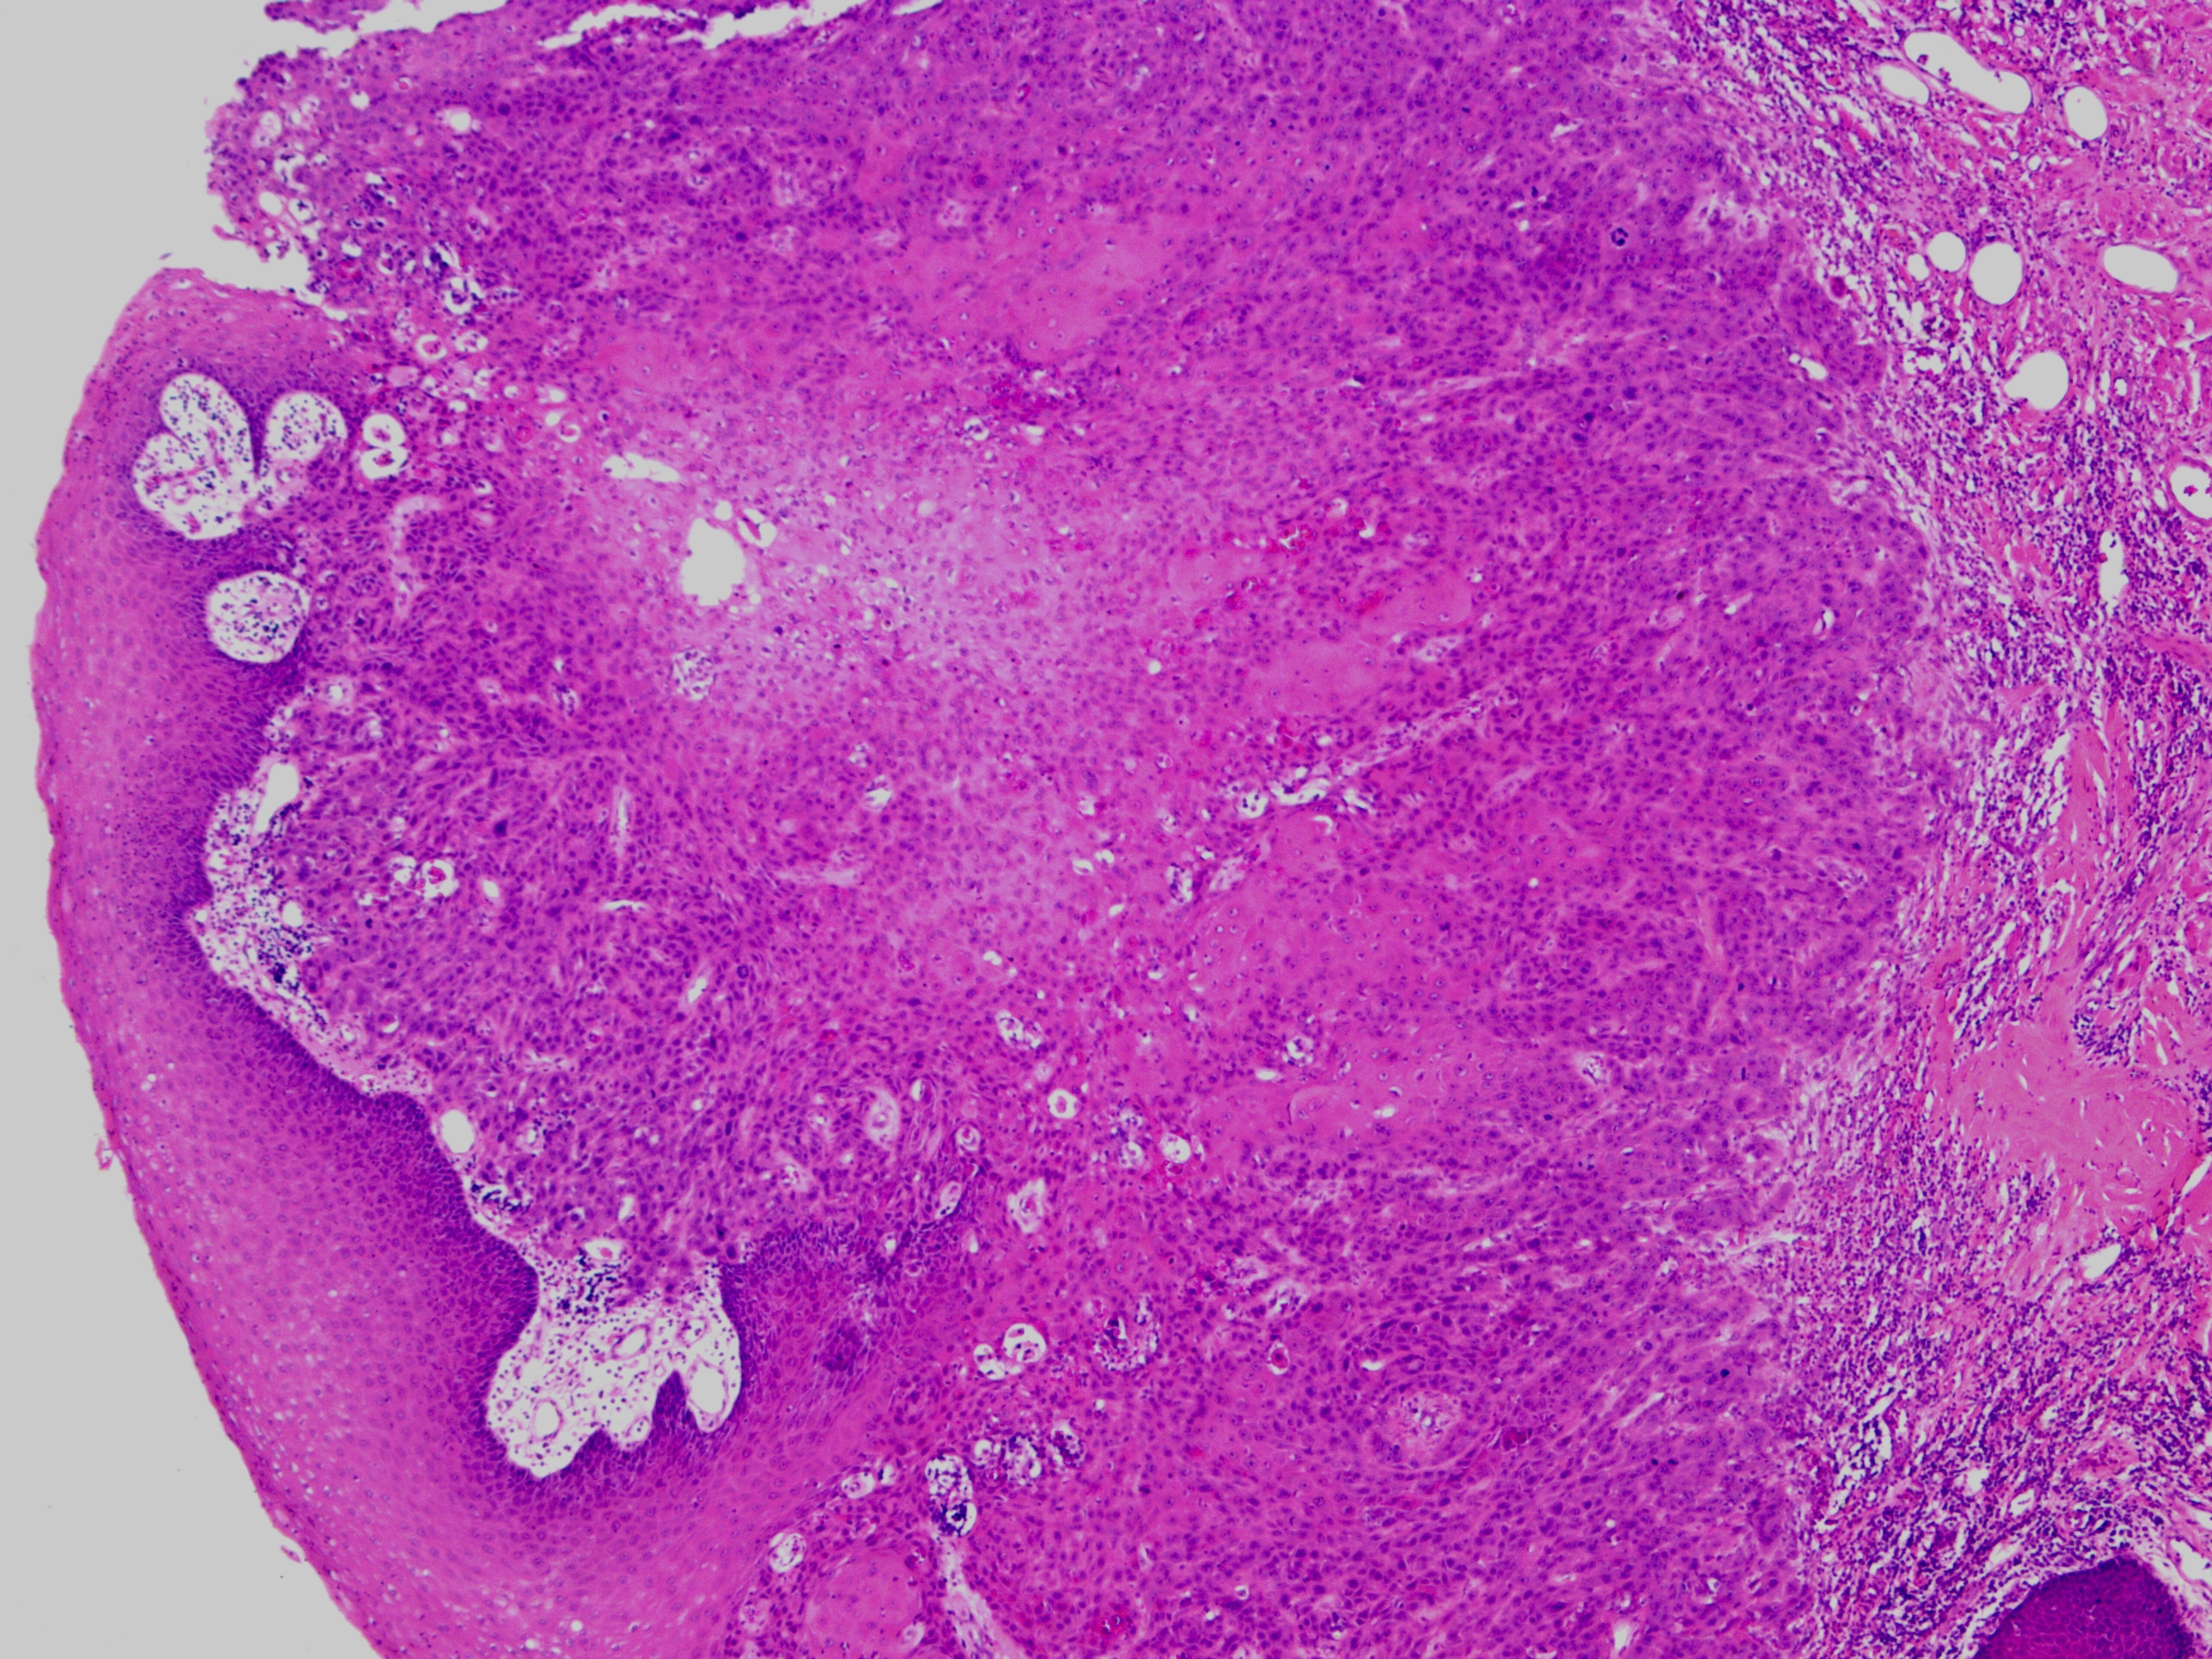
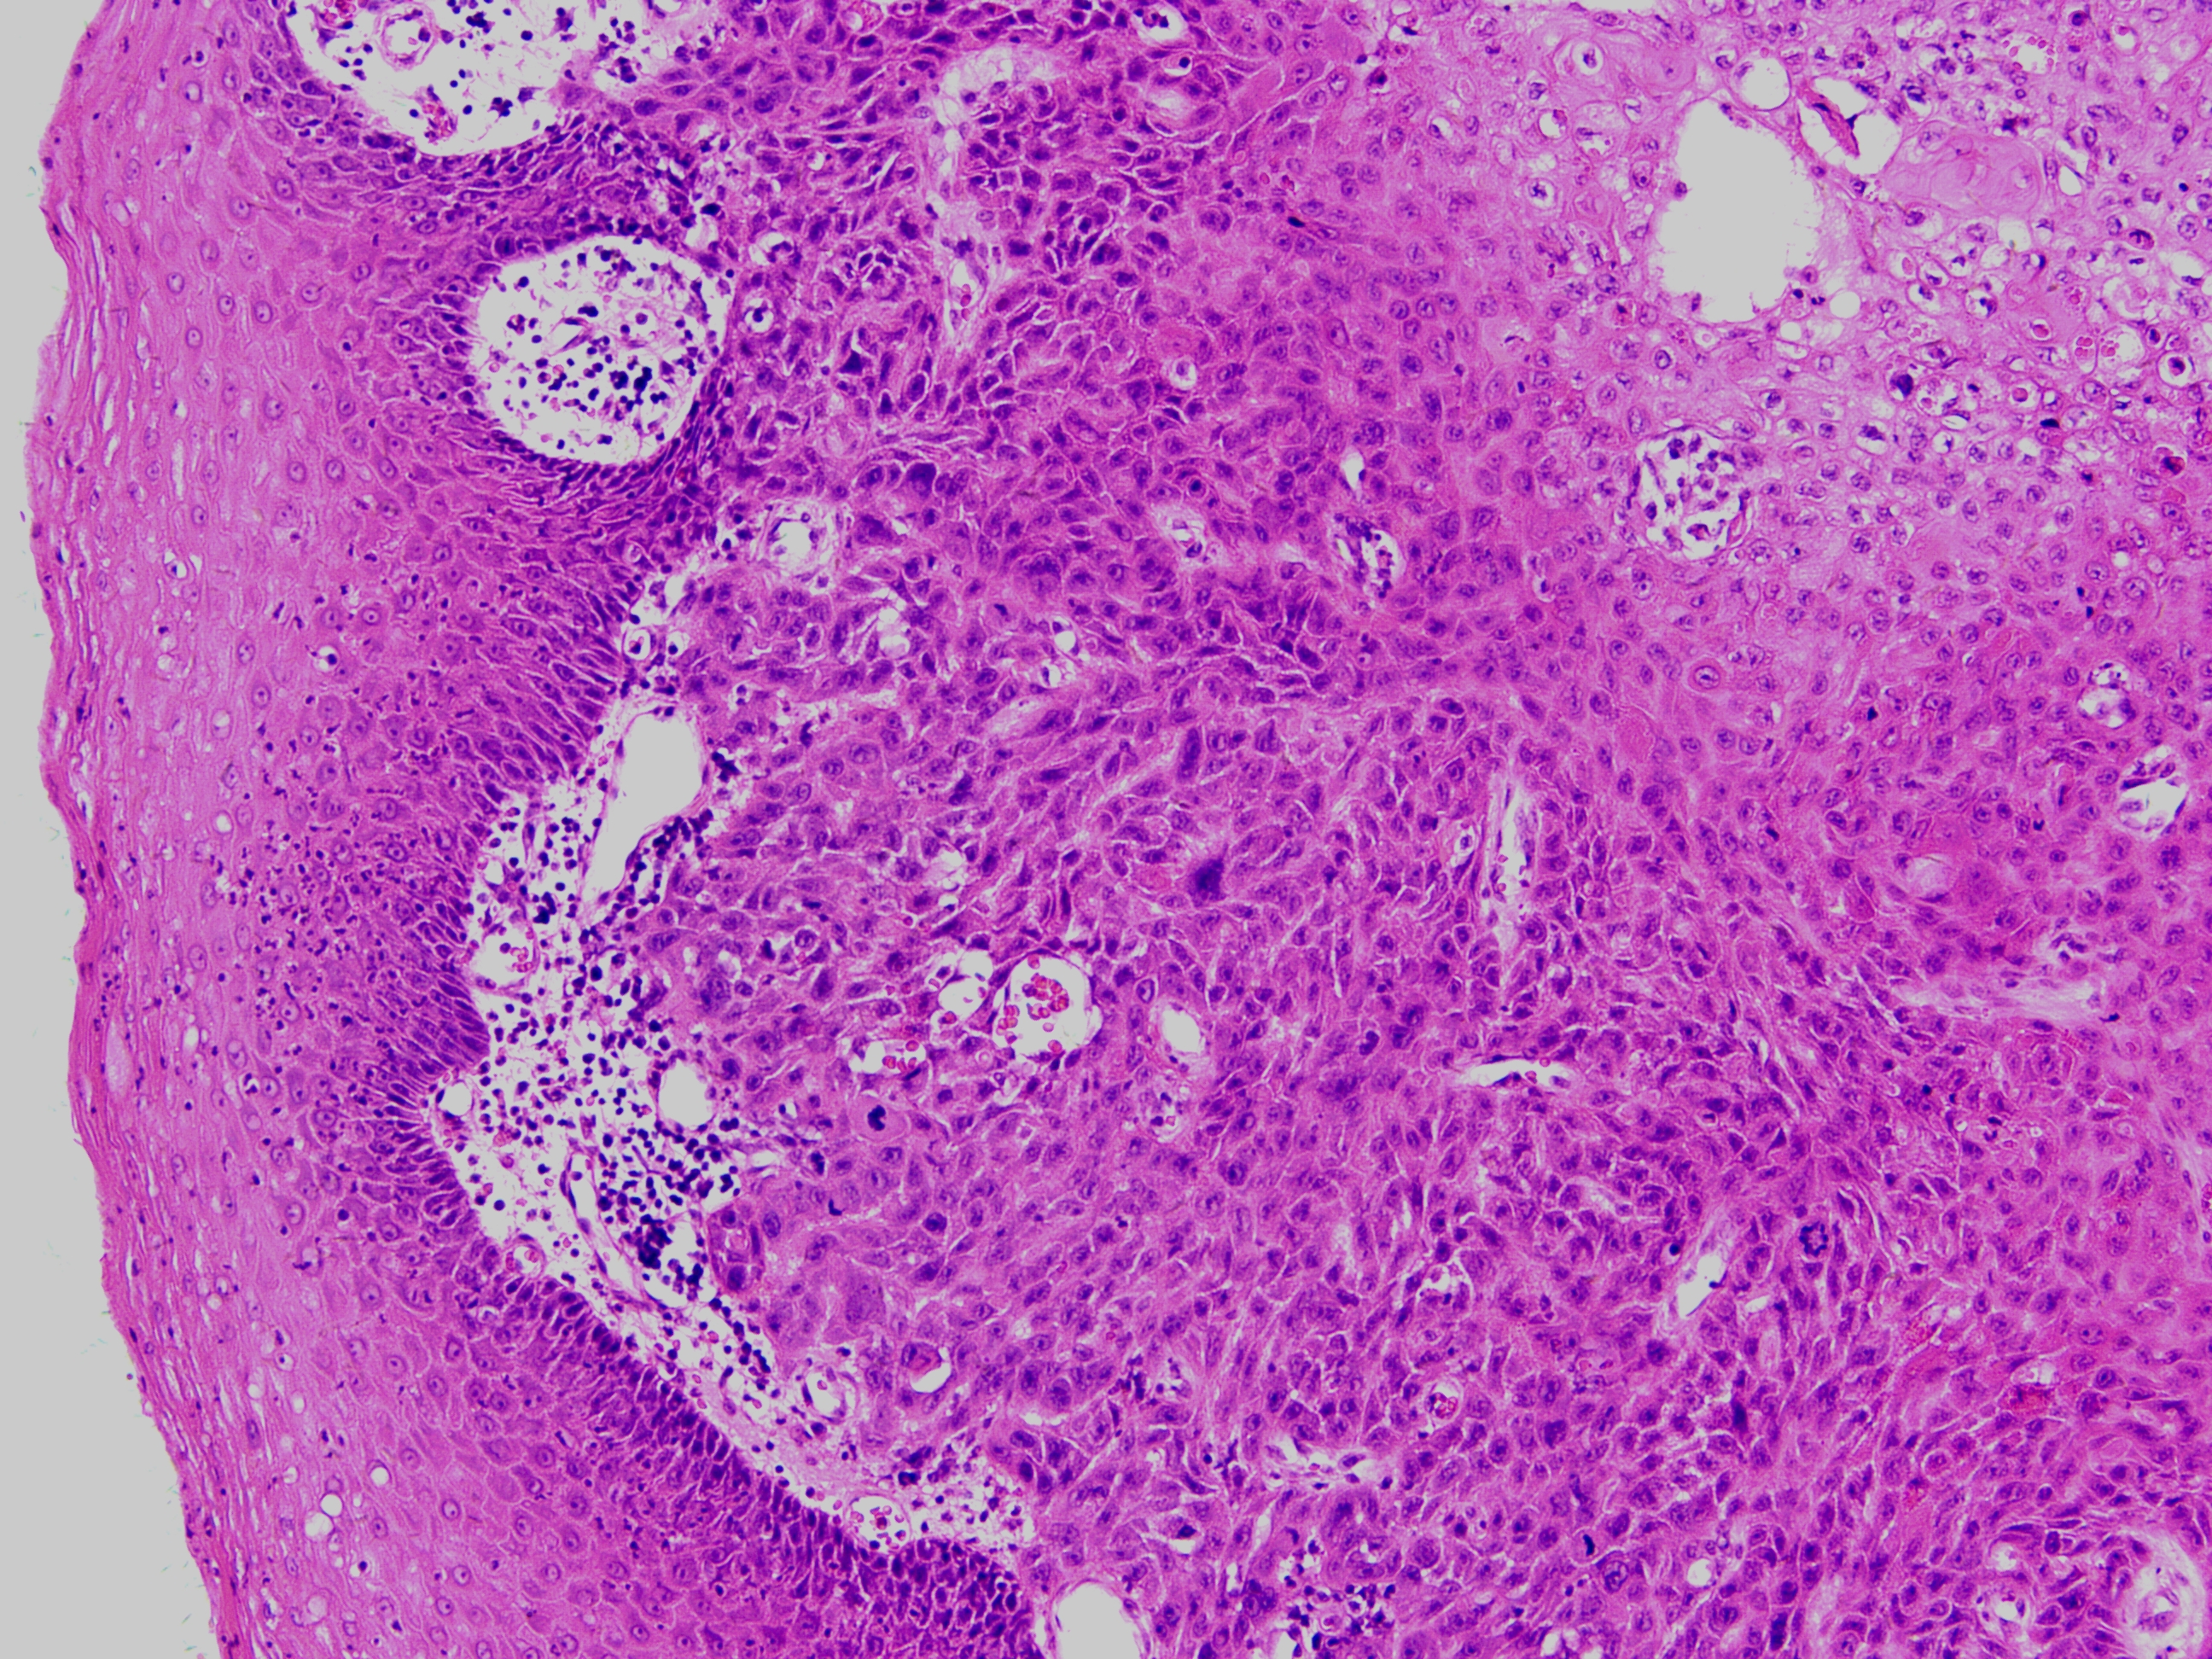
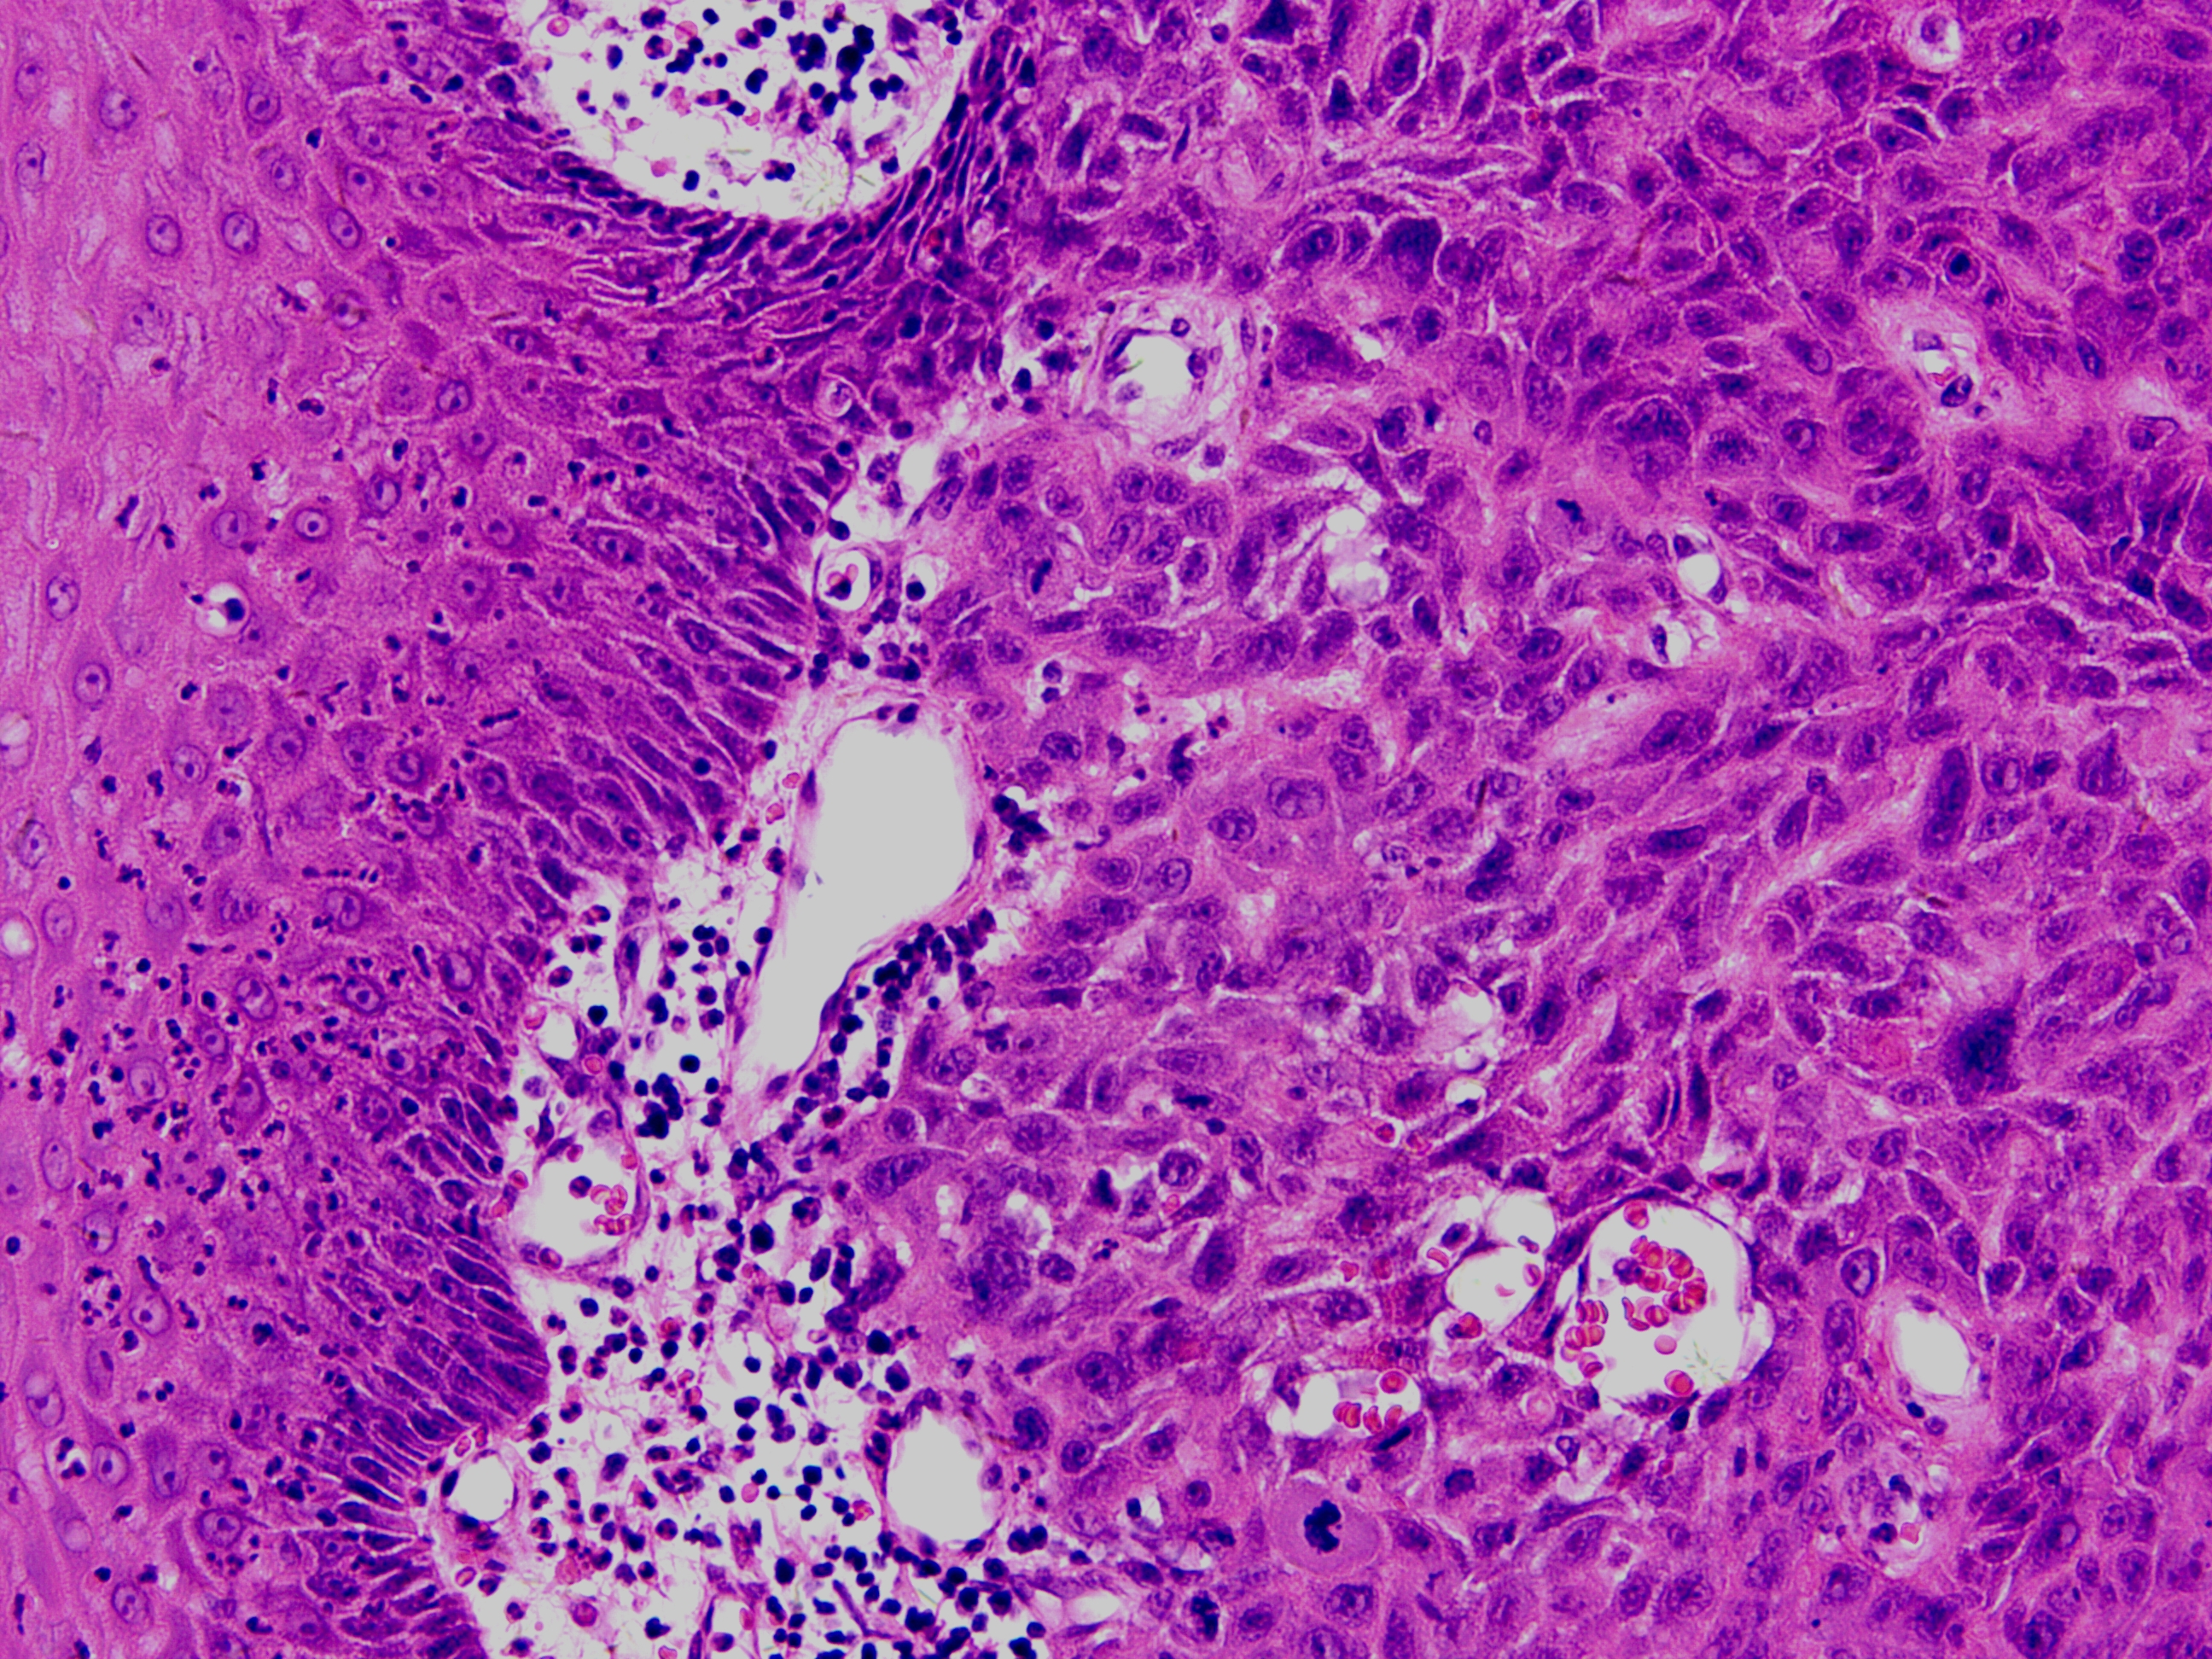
Histology of a lesion of the tongue (H&E). The pathologist photographed the lesion with objectives of 4×, 10× and 20×, in that order.
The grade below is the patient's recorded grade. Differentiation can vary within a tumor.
Pathology gave a diagnosis of moderately differentiated oral squamous cell carcinoma.